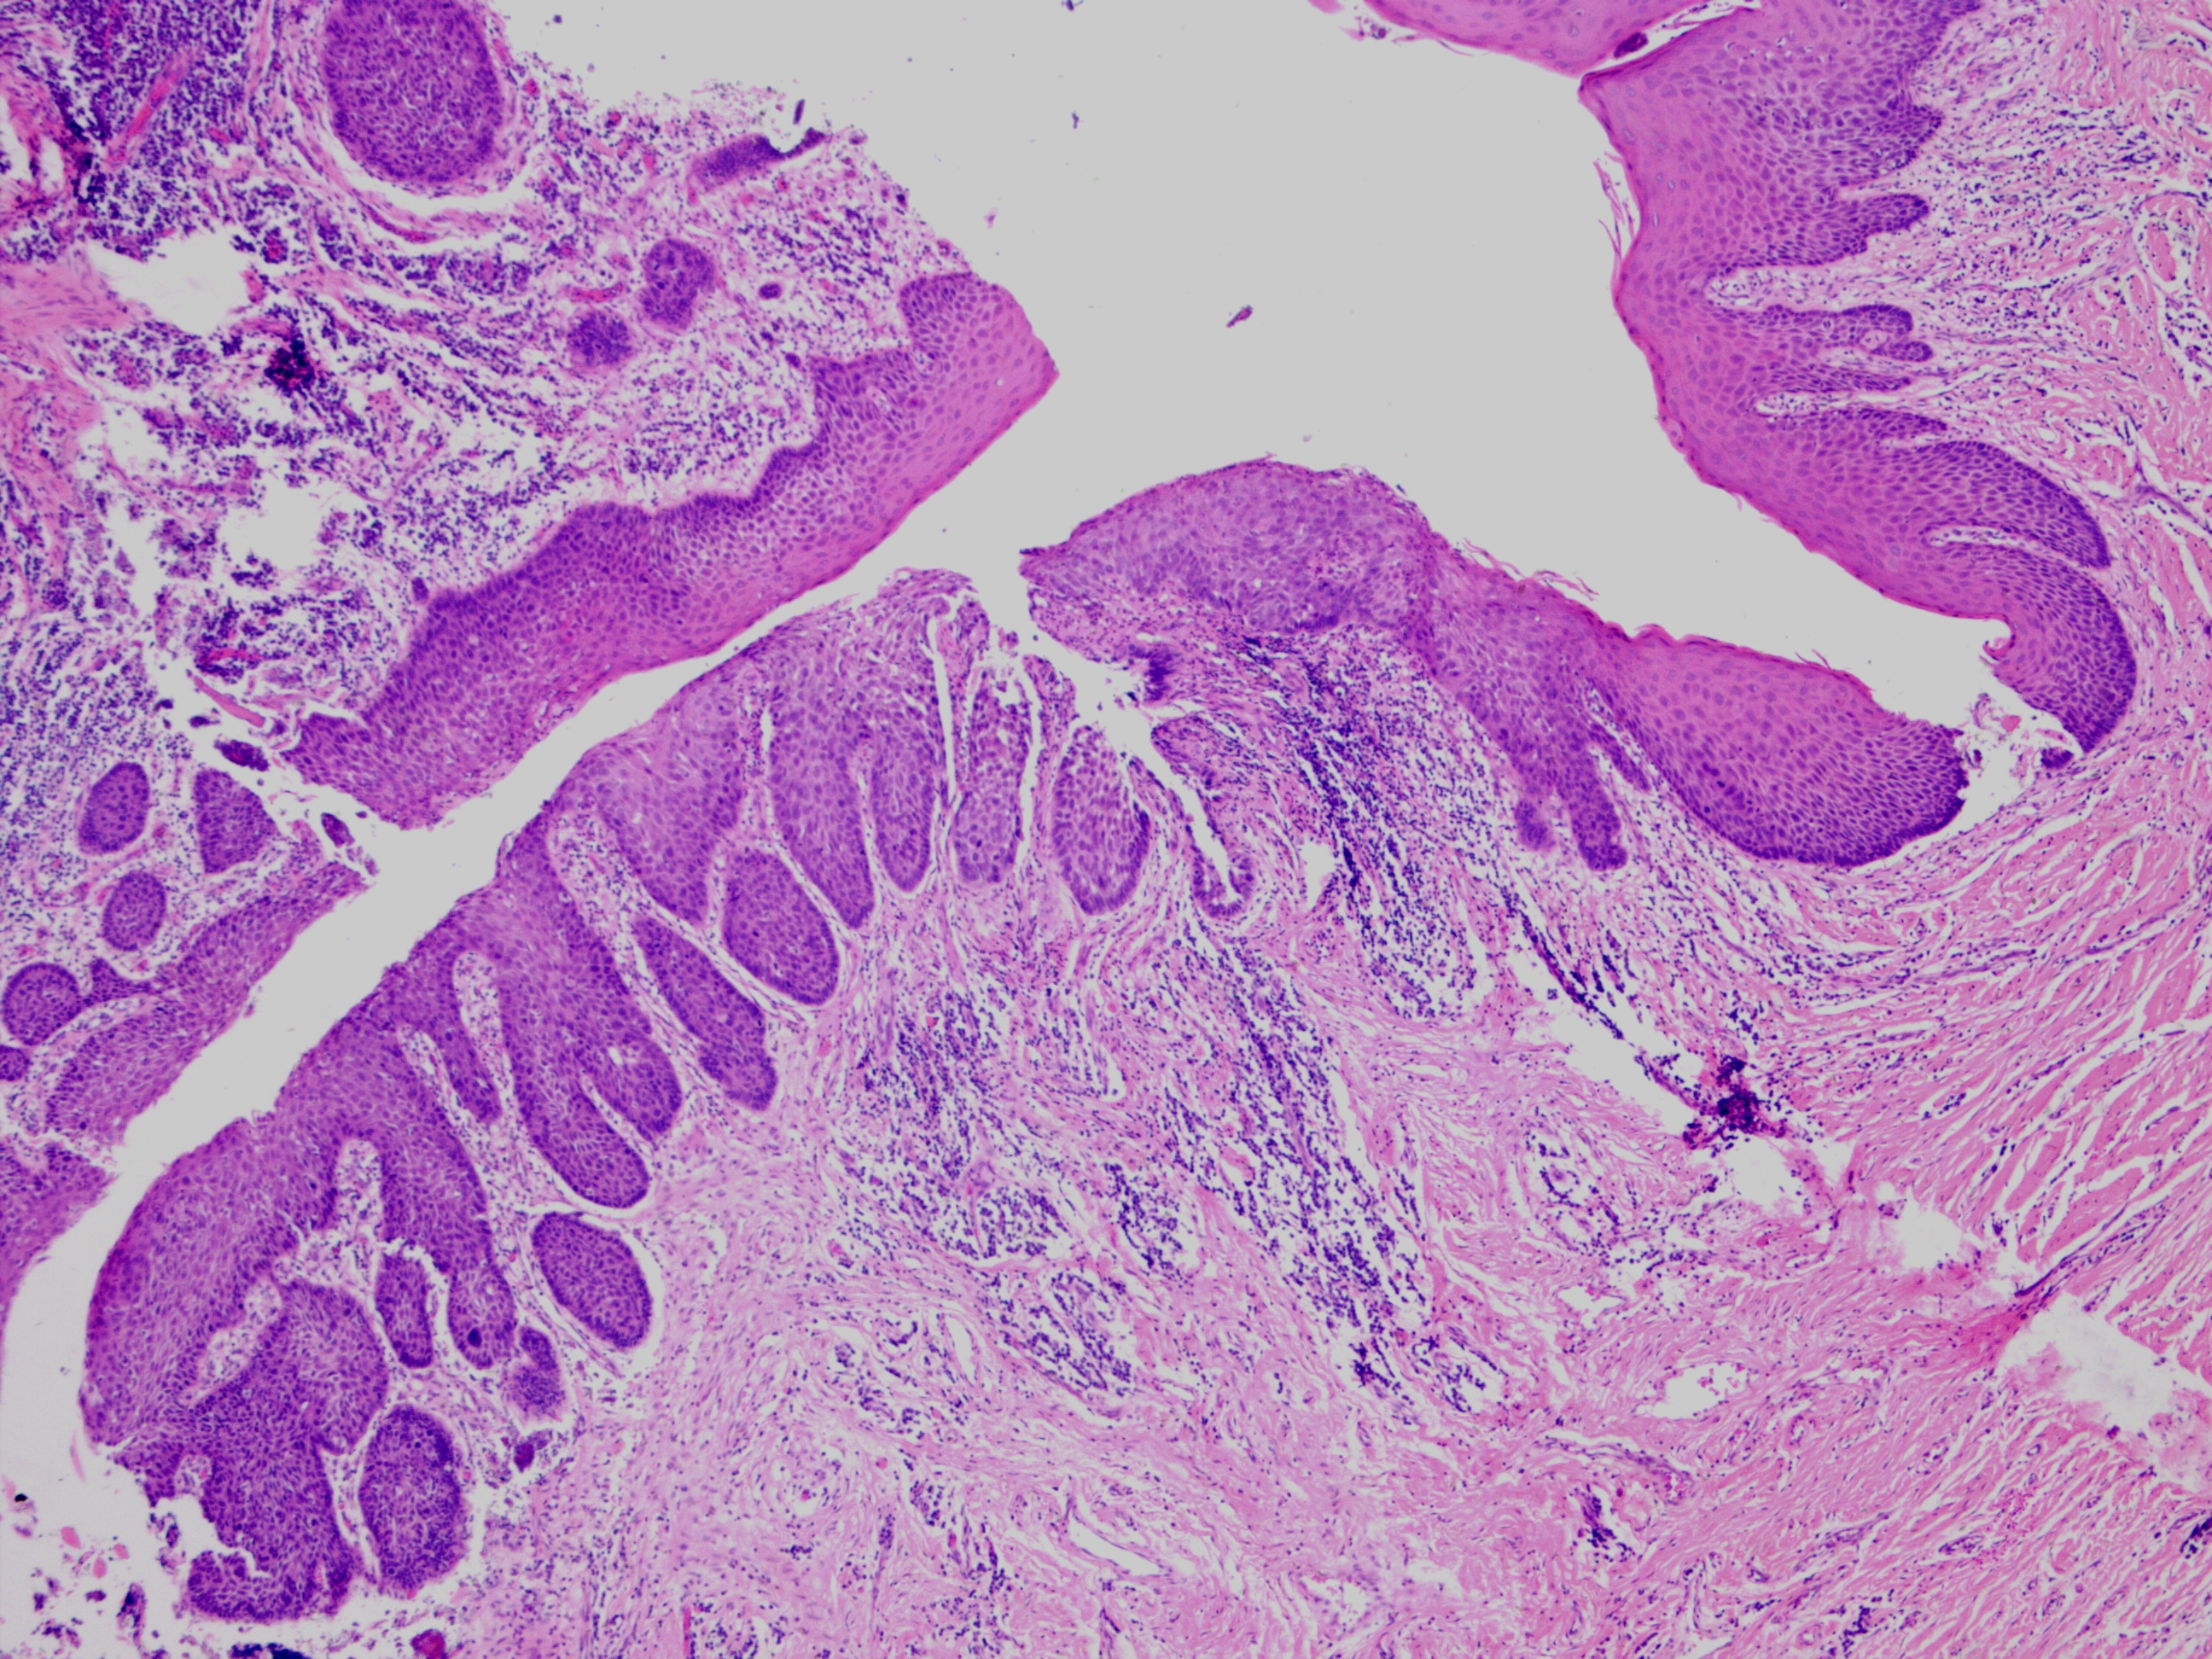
View 1: original magnification x40.
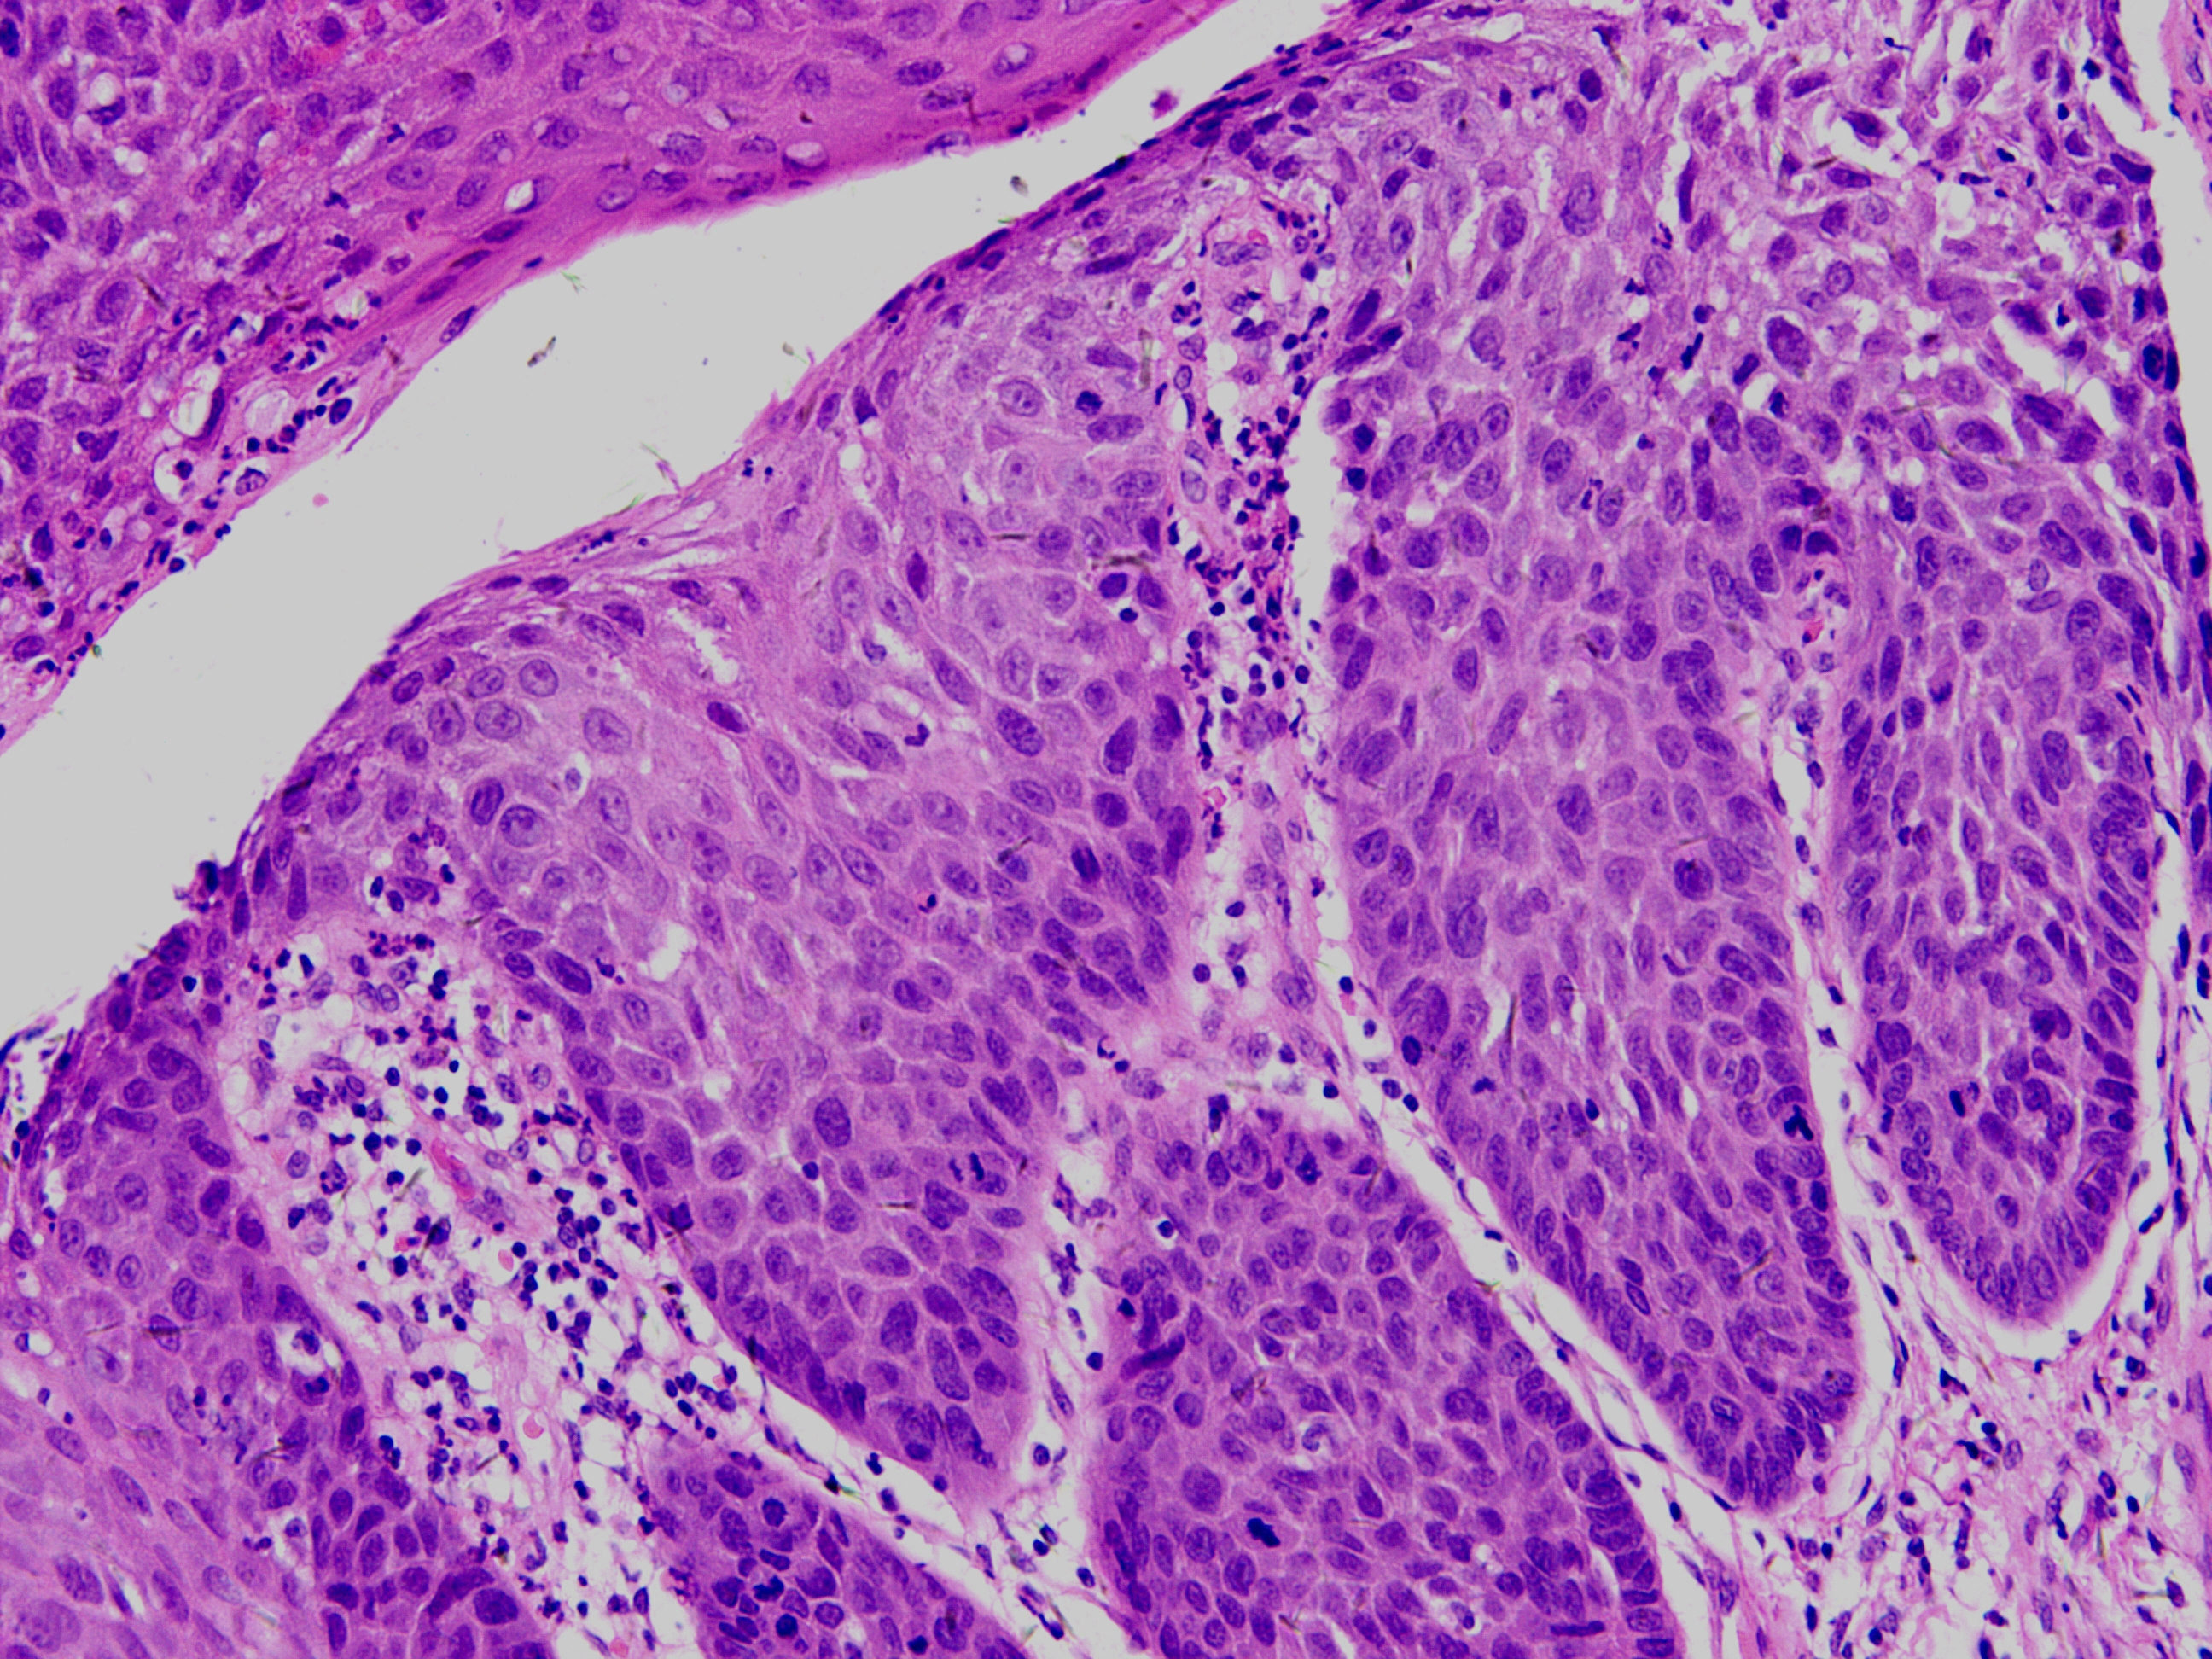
View 2: original magnification x200.
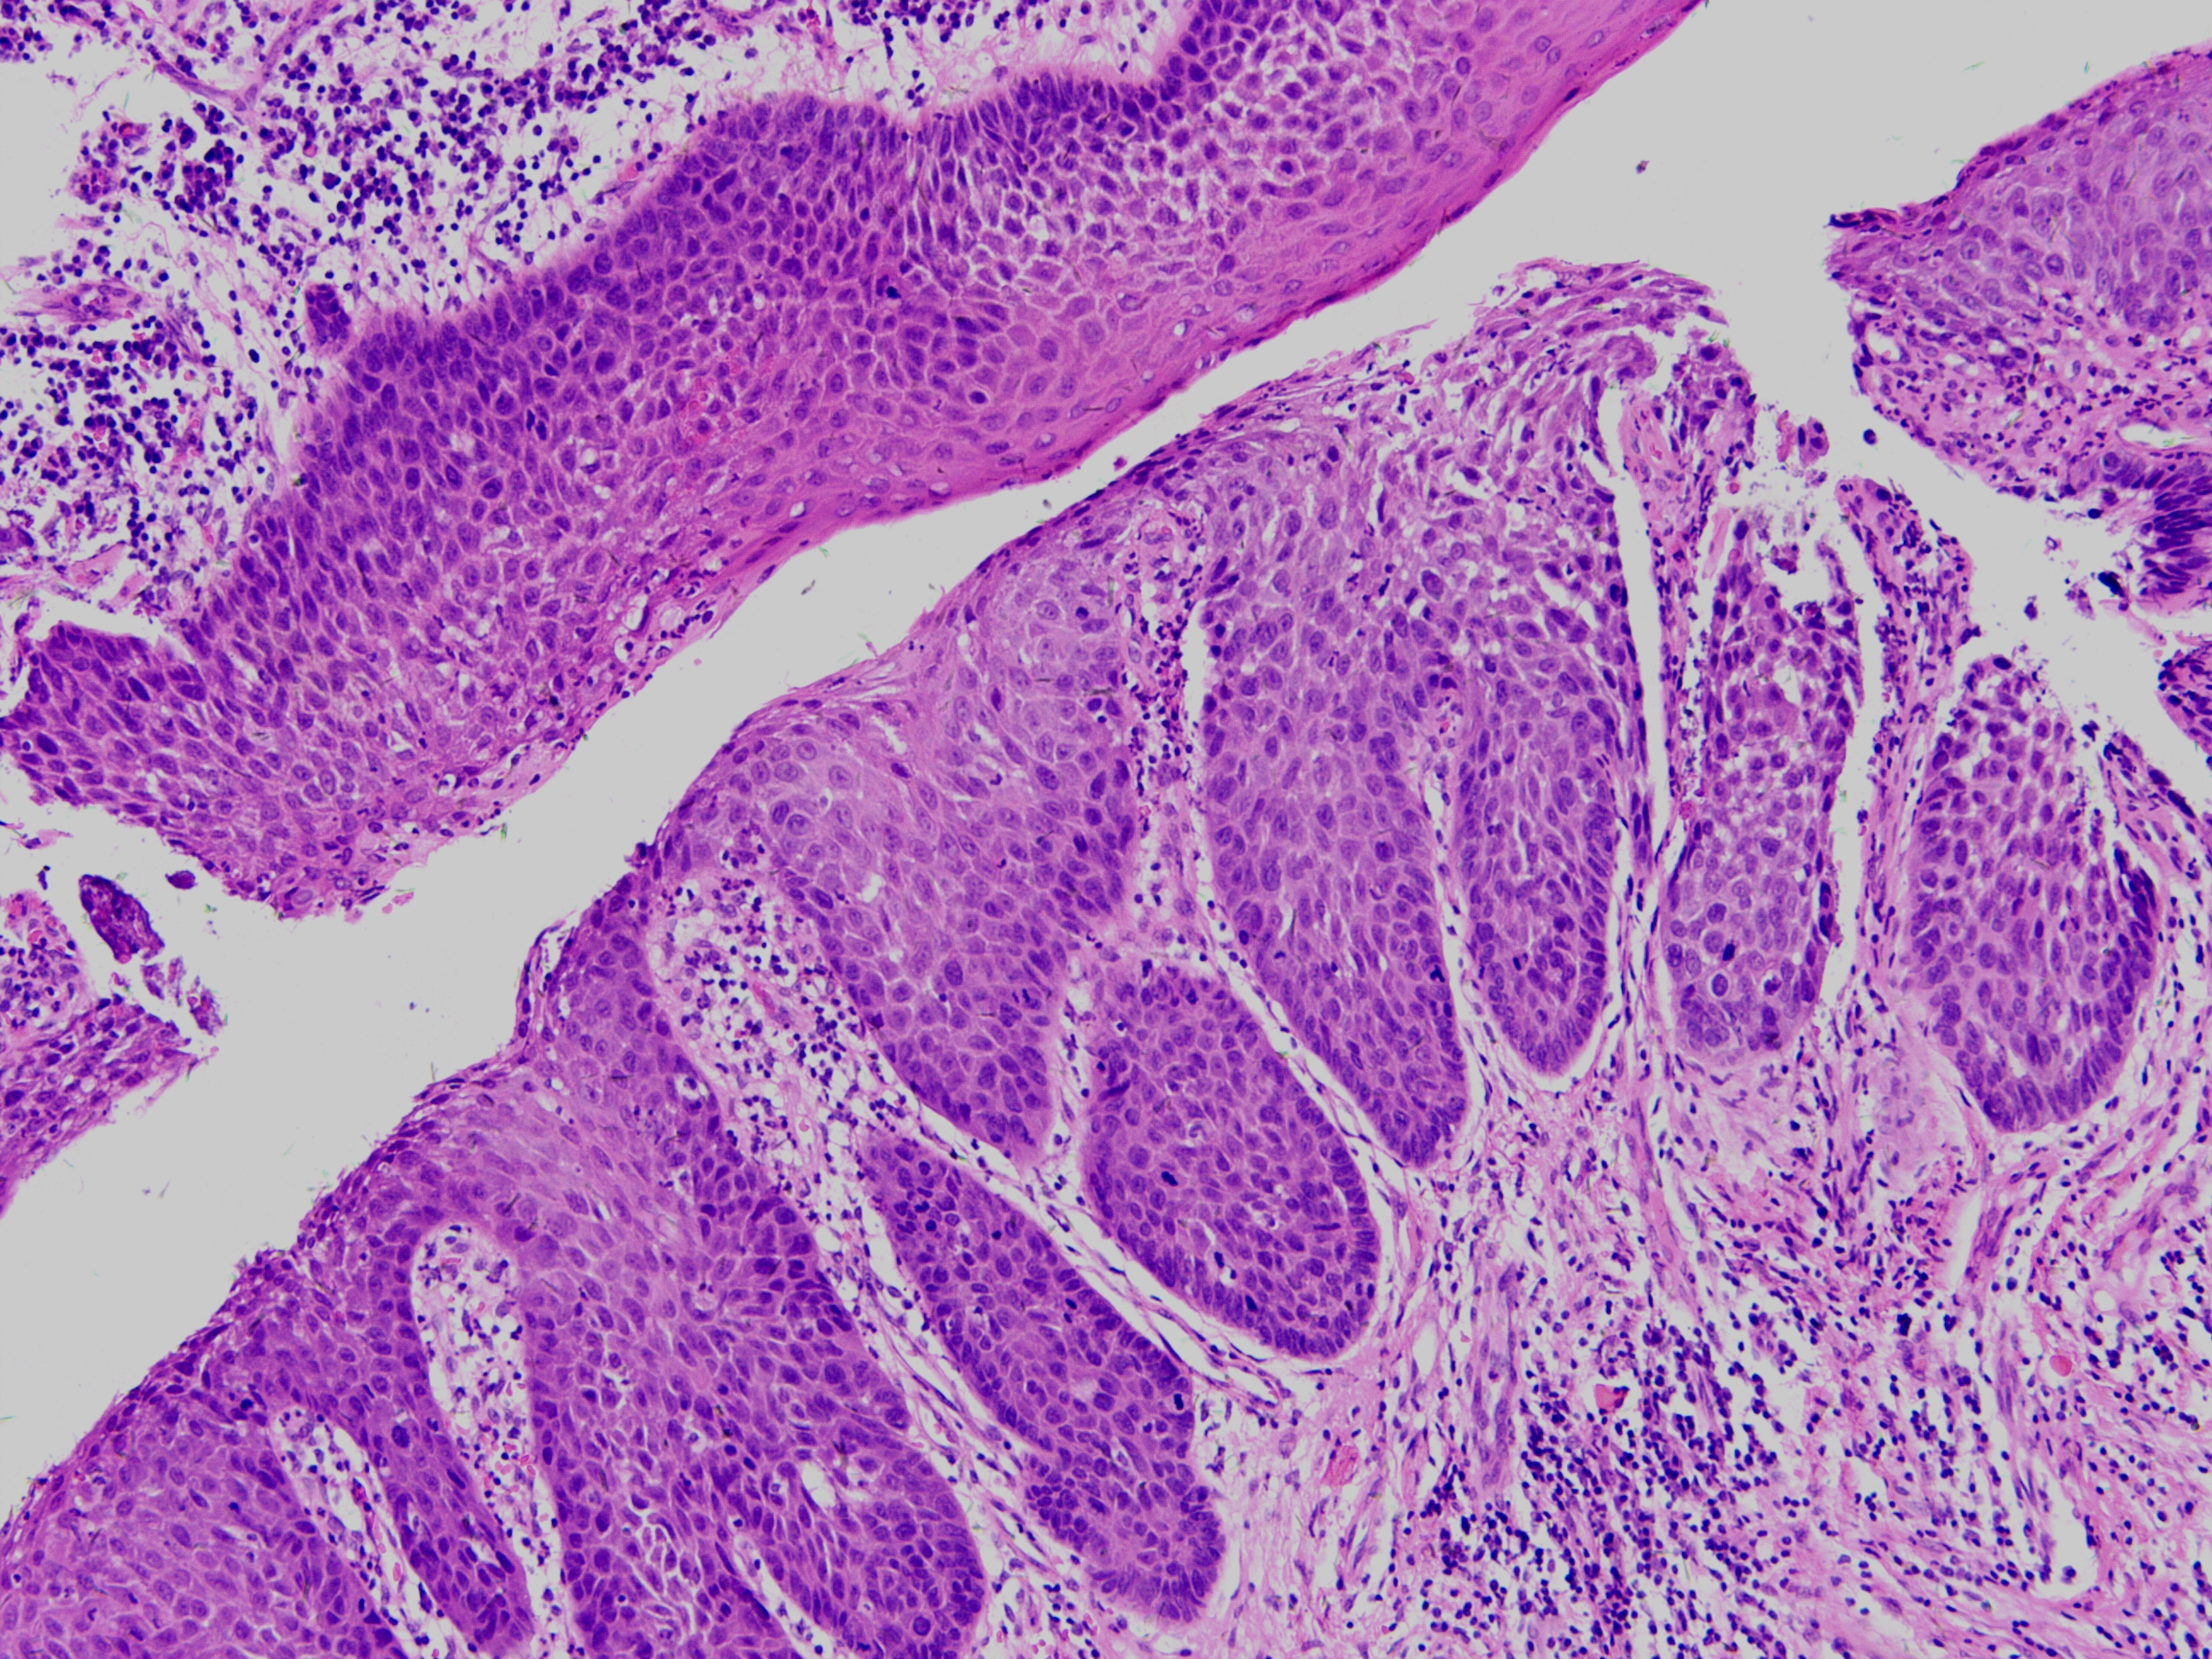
View 3: original magnification x100.
Light microscopy, hematoxylin and eosin stain, tissue from the tongue. In view is the lesion.
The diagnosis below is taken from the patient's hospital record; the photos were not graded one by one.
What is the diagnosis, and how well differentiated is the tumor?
Moderately differentiated squamous cell carcinoma of the tongue.